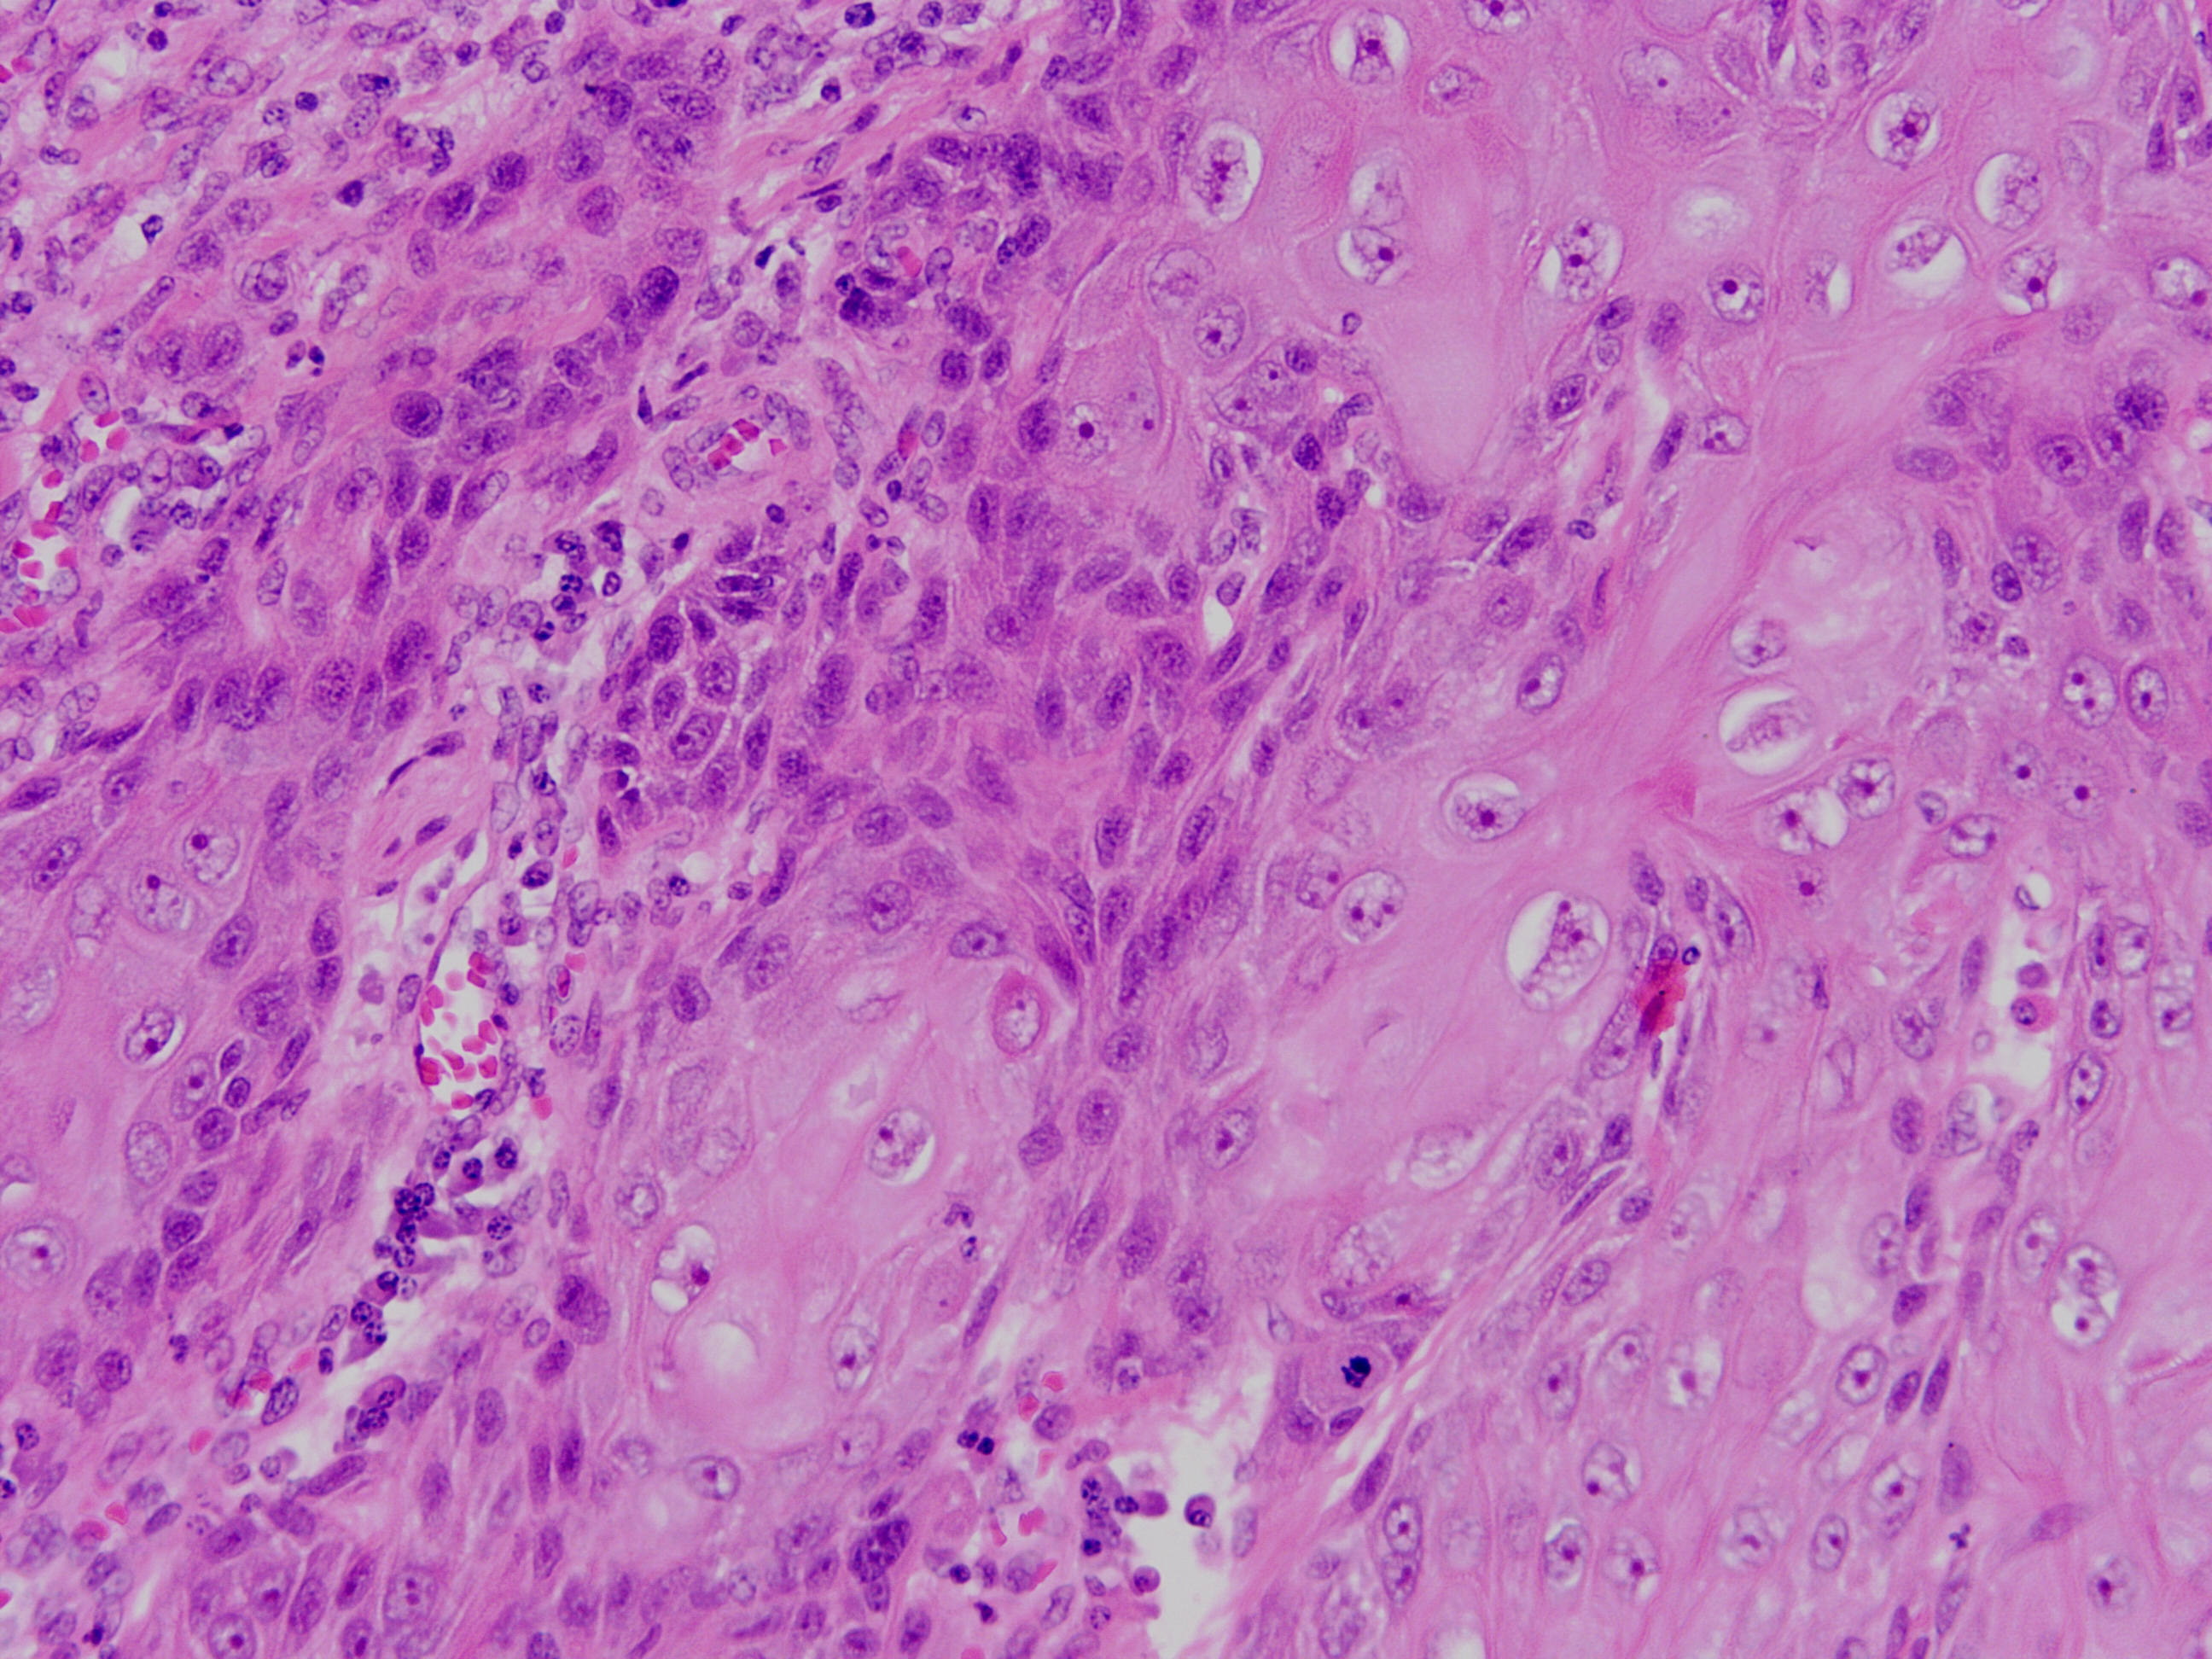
Figure 1. H&E, total magnification 200×.
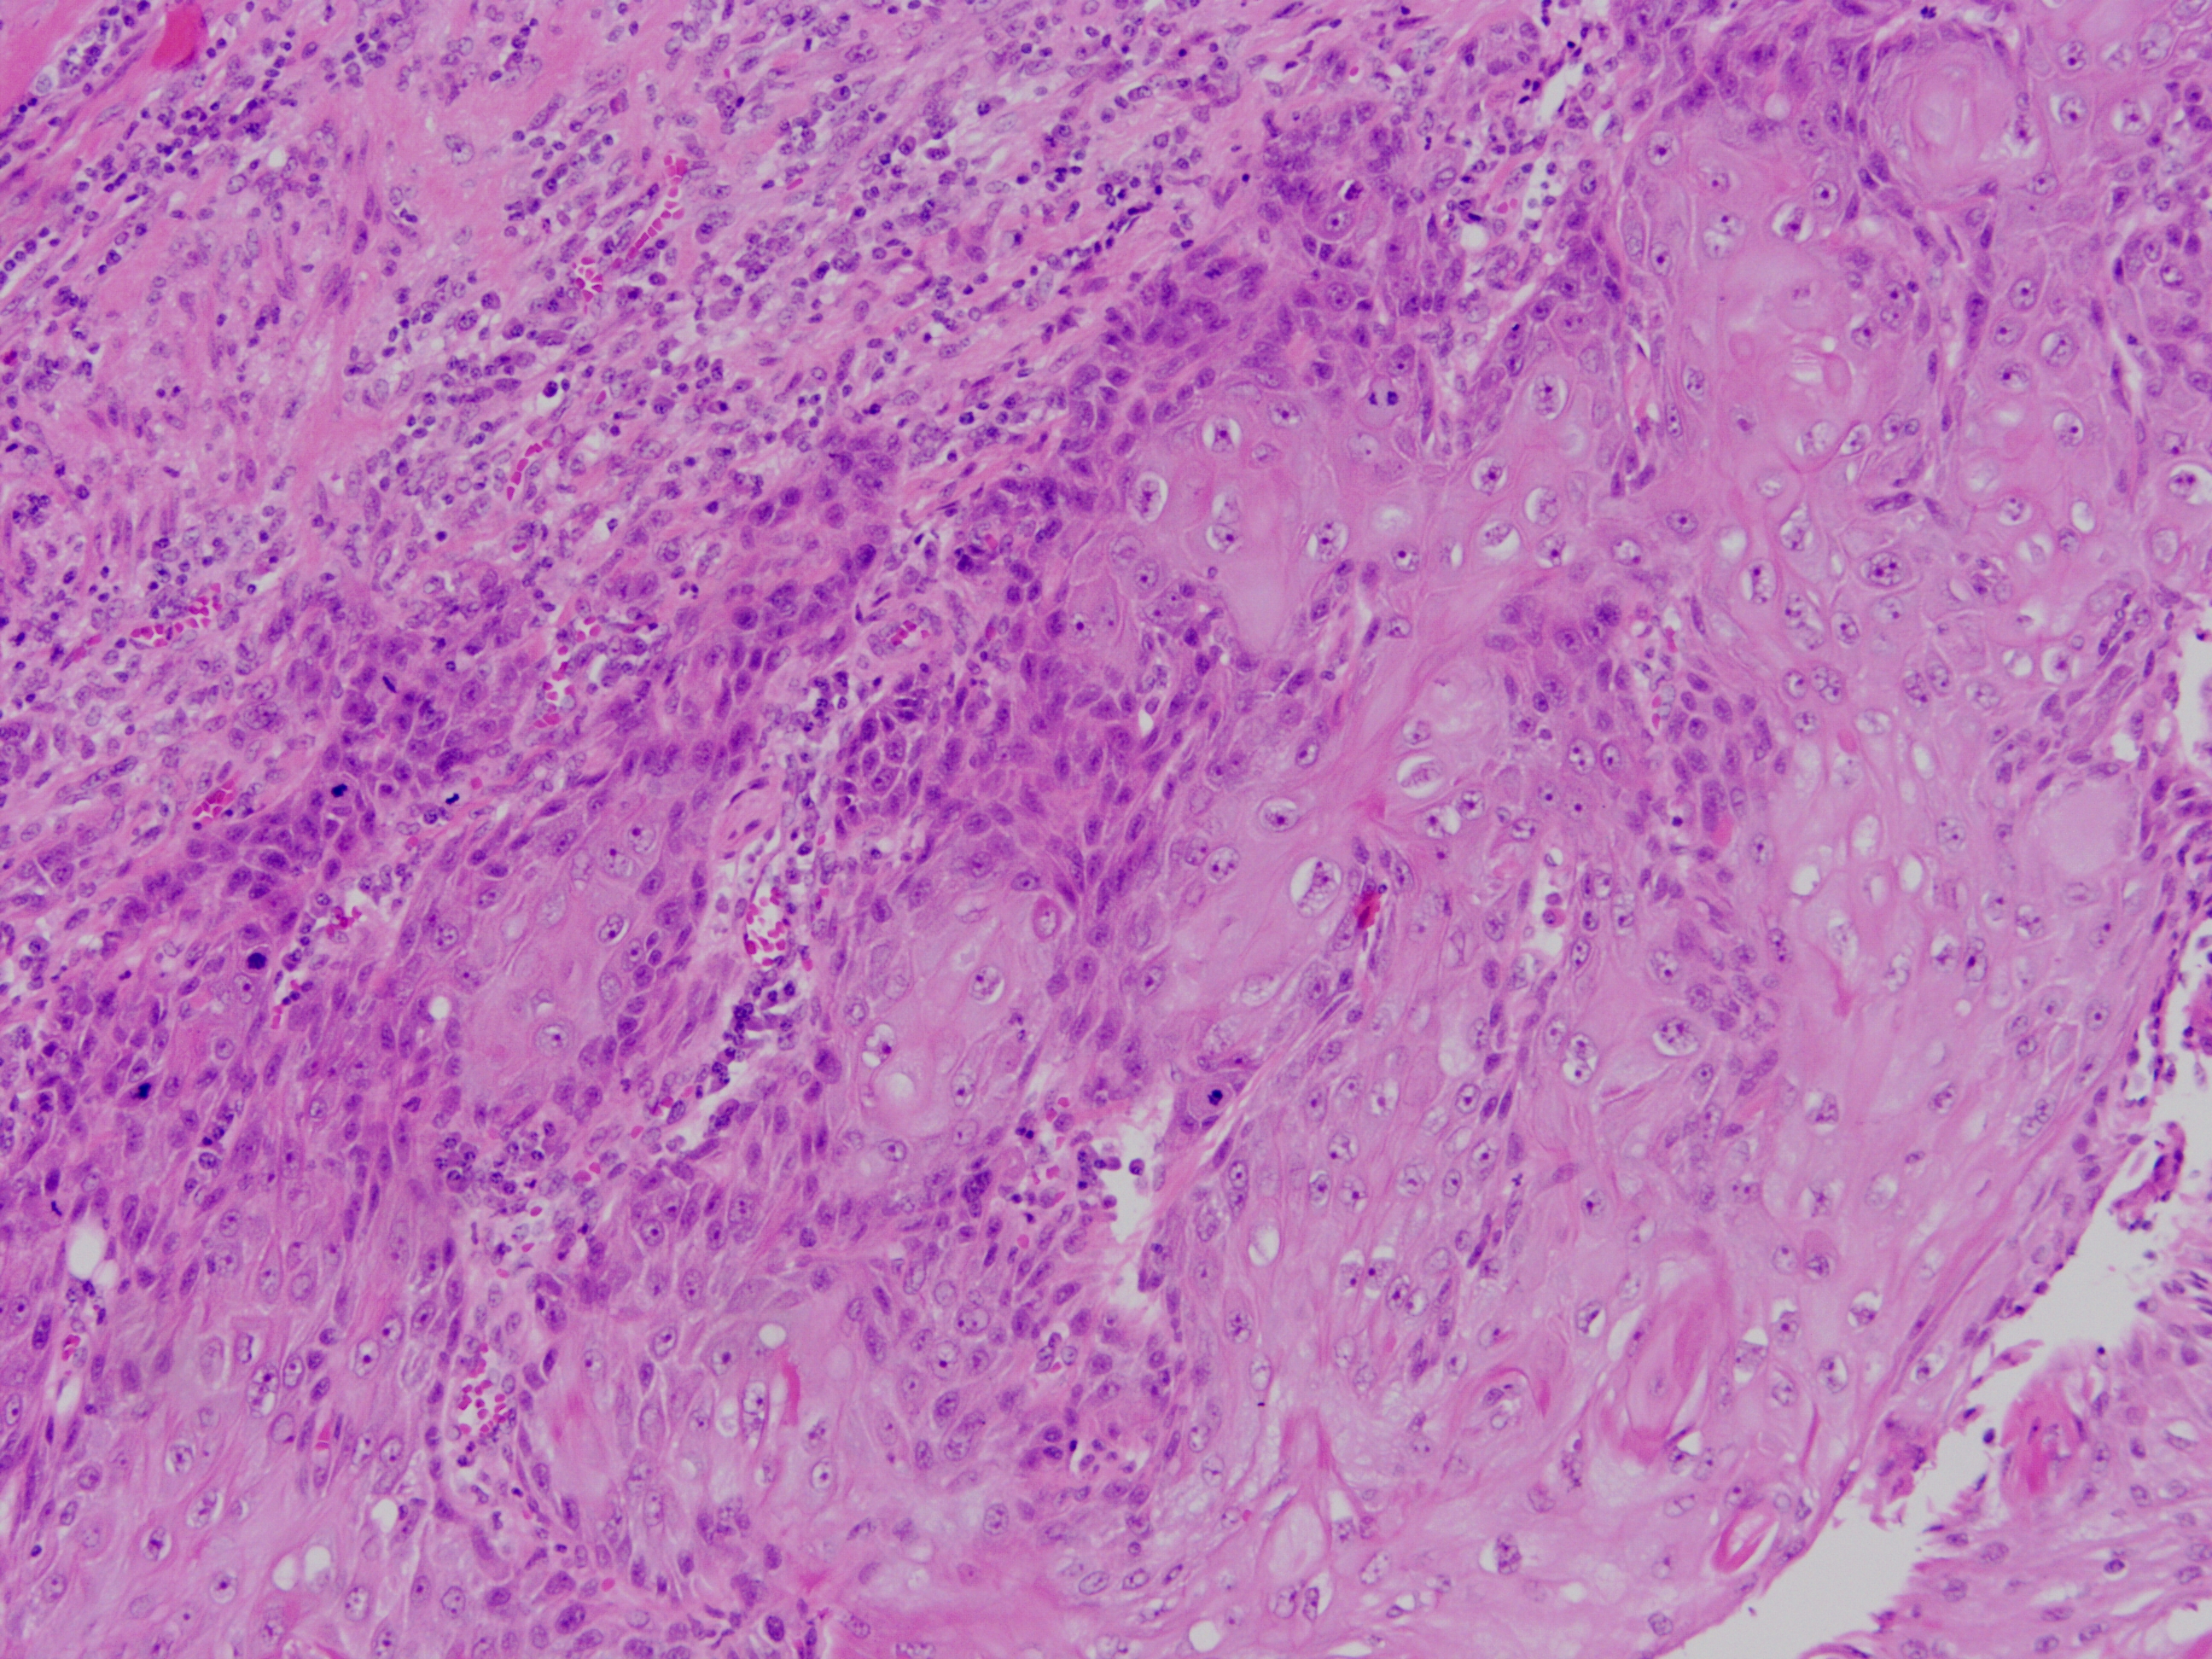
Figure 2. H&E, total magnification 100×.
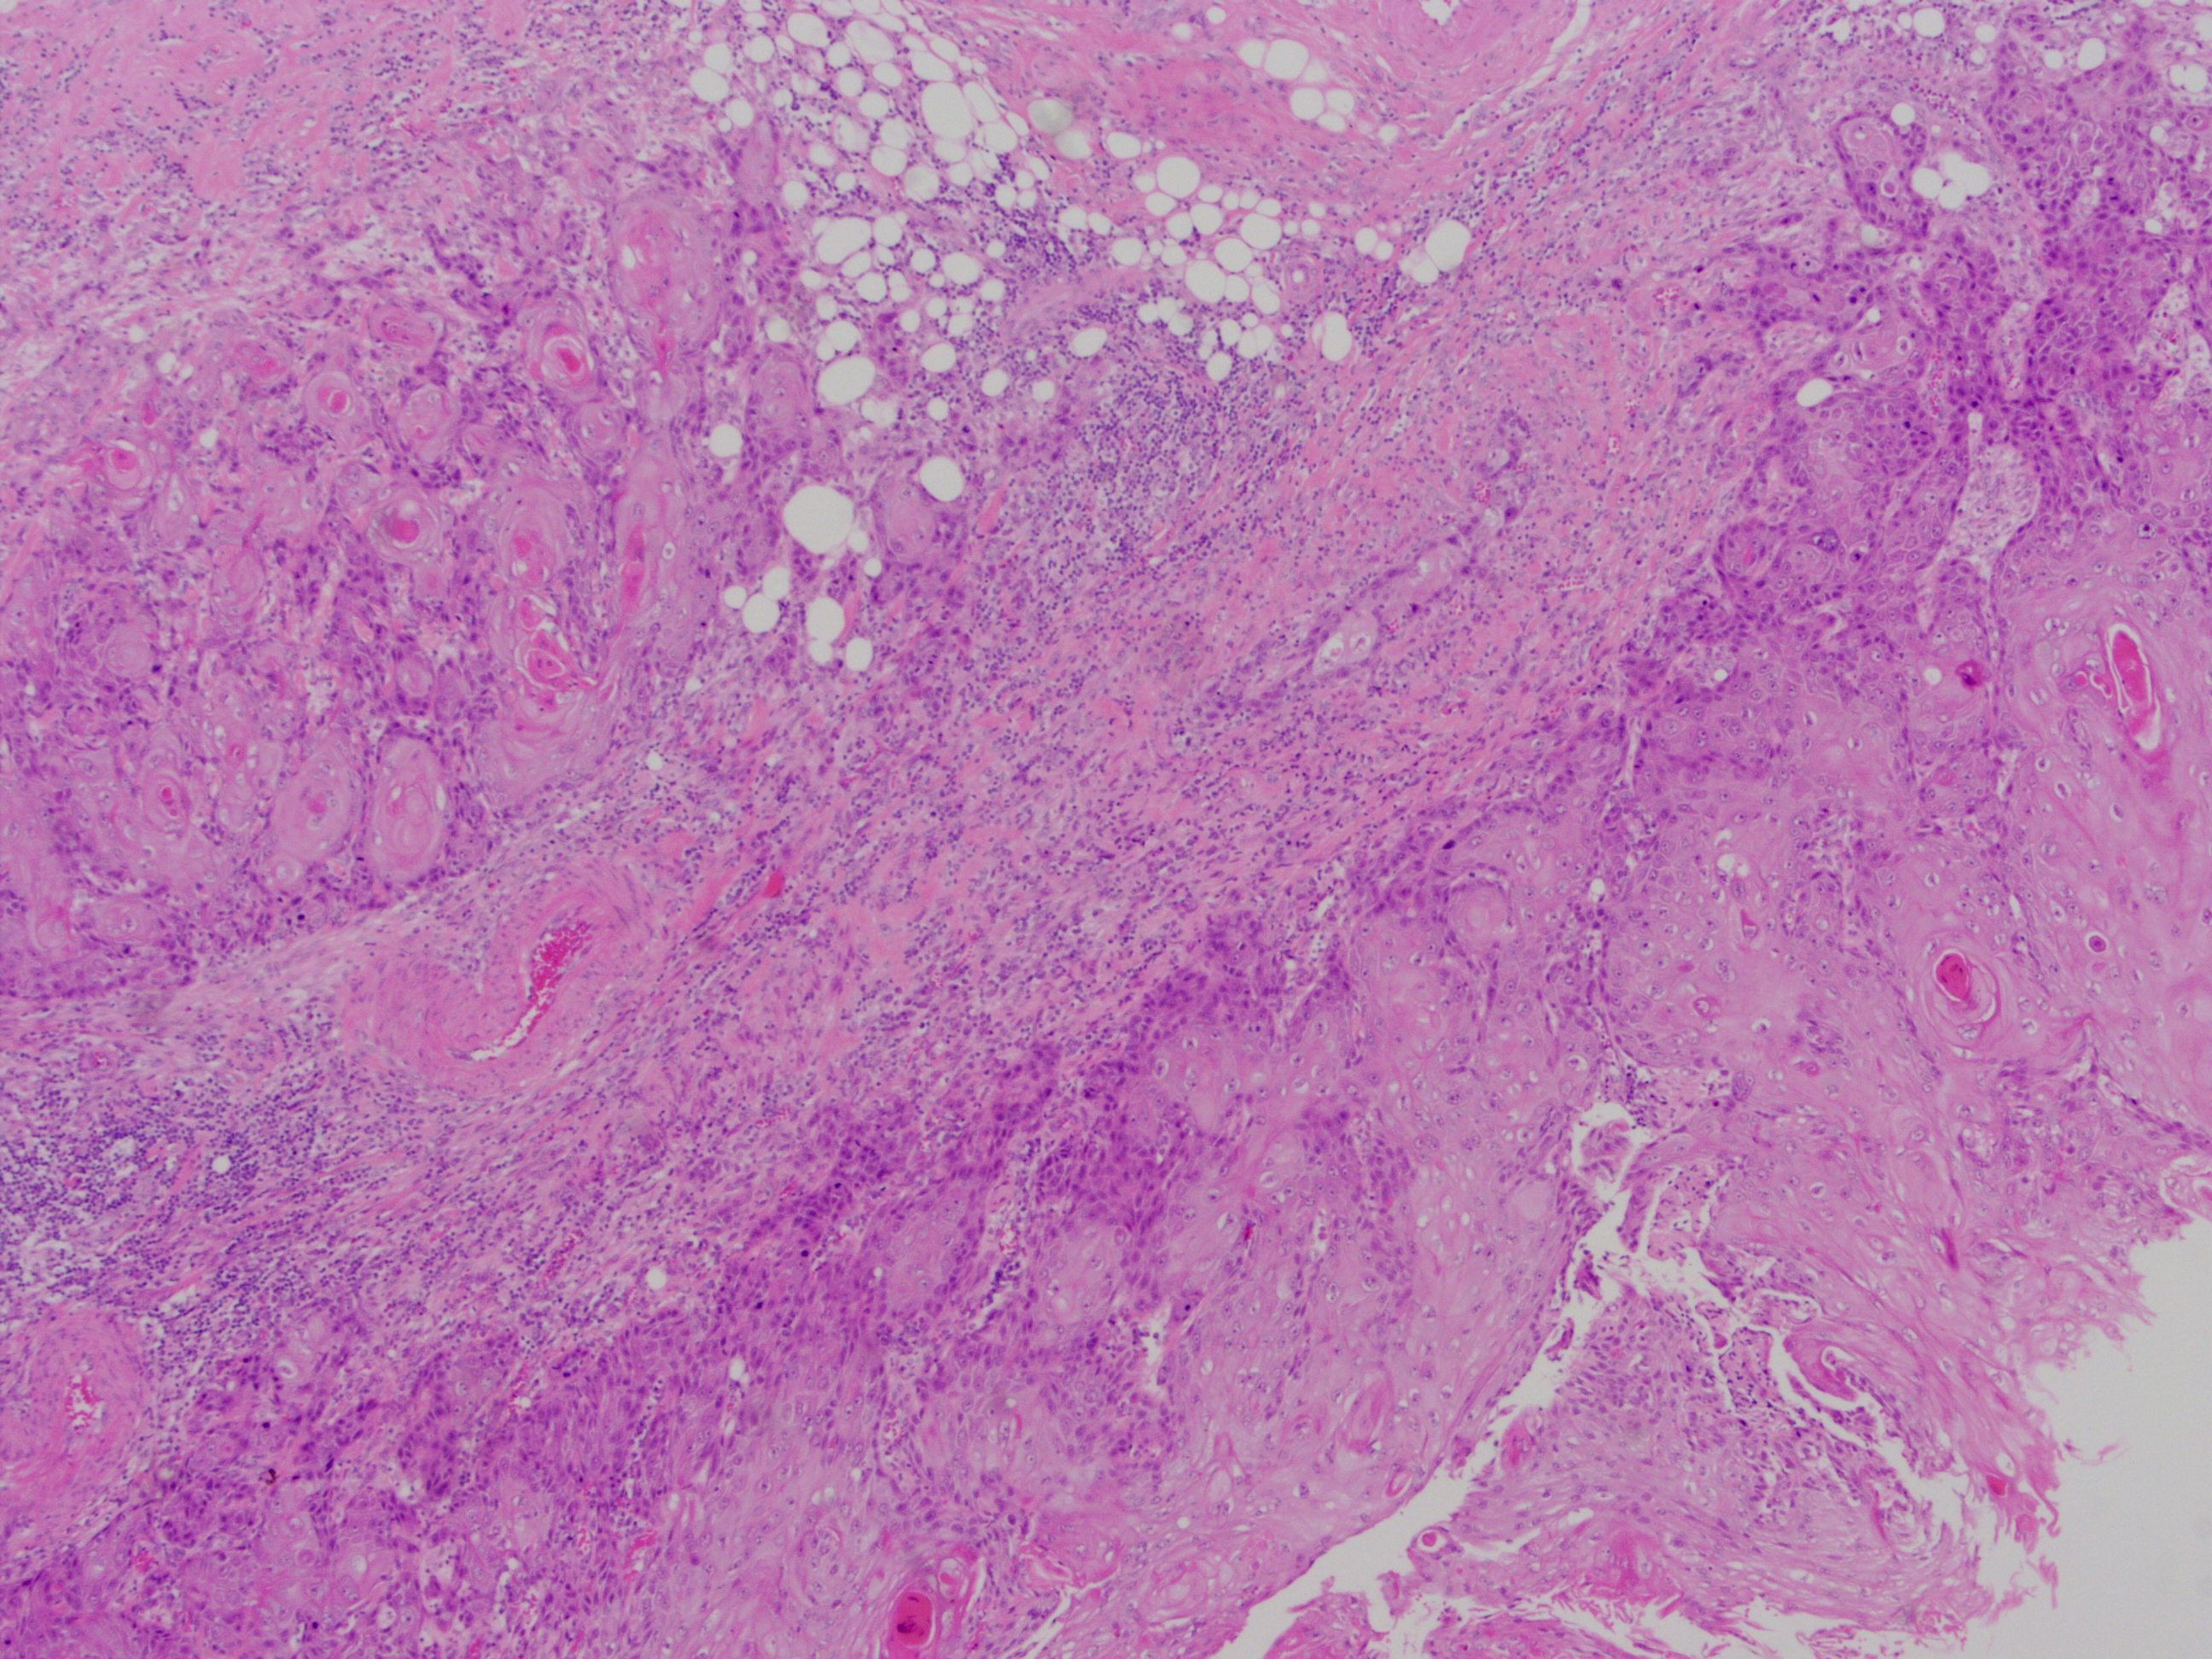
Figure 3. H&E, total magnification 40×.
H&E-stained tissue from a patient who had surgery for a lesion of the gingiva or jaw. The photos show the tumor core.
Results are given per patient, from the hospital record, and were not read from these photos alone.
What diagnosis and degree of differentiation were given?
Oral squamous cell carcinoma, well differentiated.
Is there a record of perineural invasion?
No.
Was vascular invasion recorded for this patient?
No, none was recorded.
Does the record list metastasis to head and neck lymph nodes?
No, none was recorded.
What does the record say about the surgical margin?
Clear of tumor.